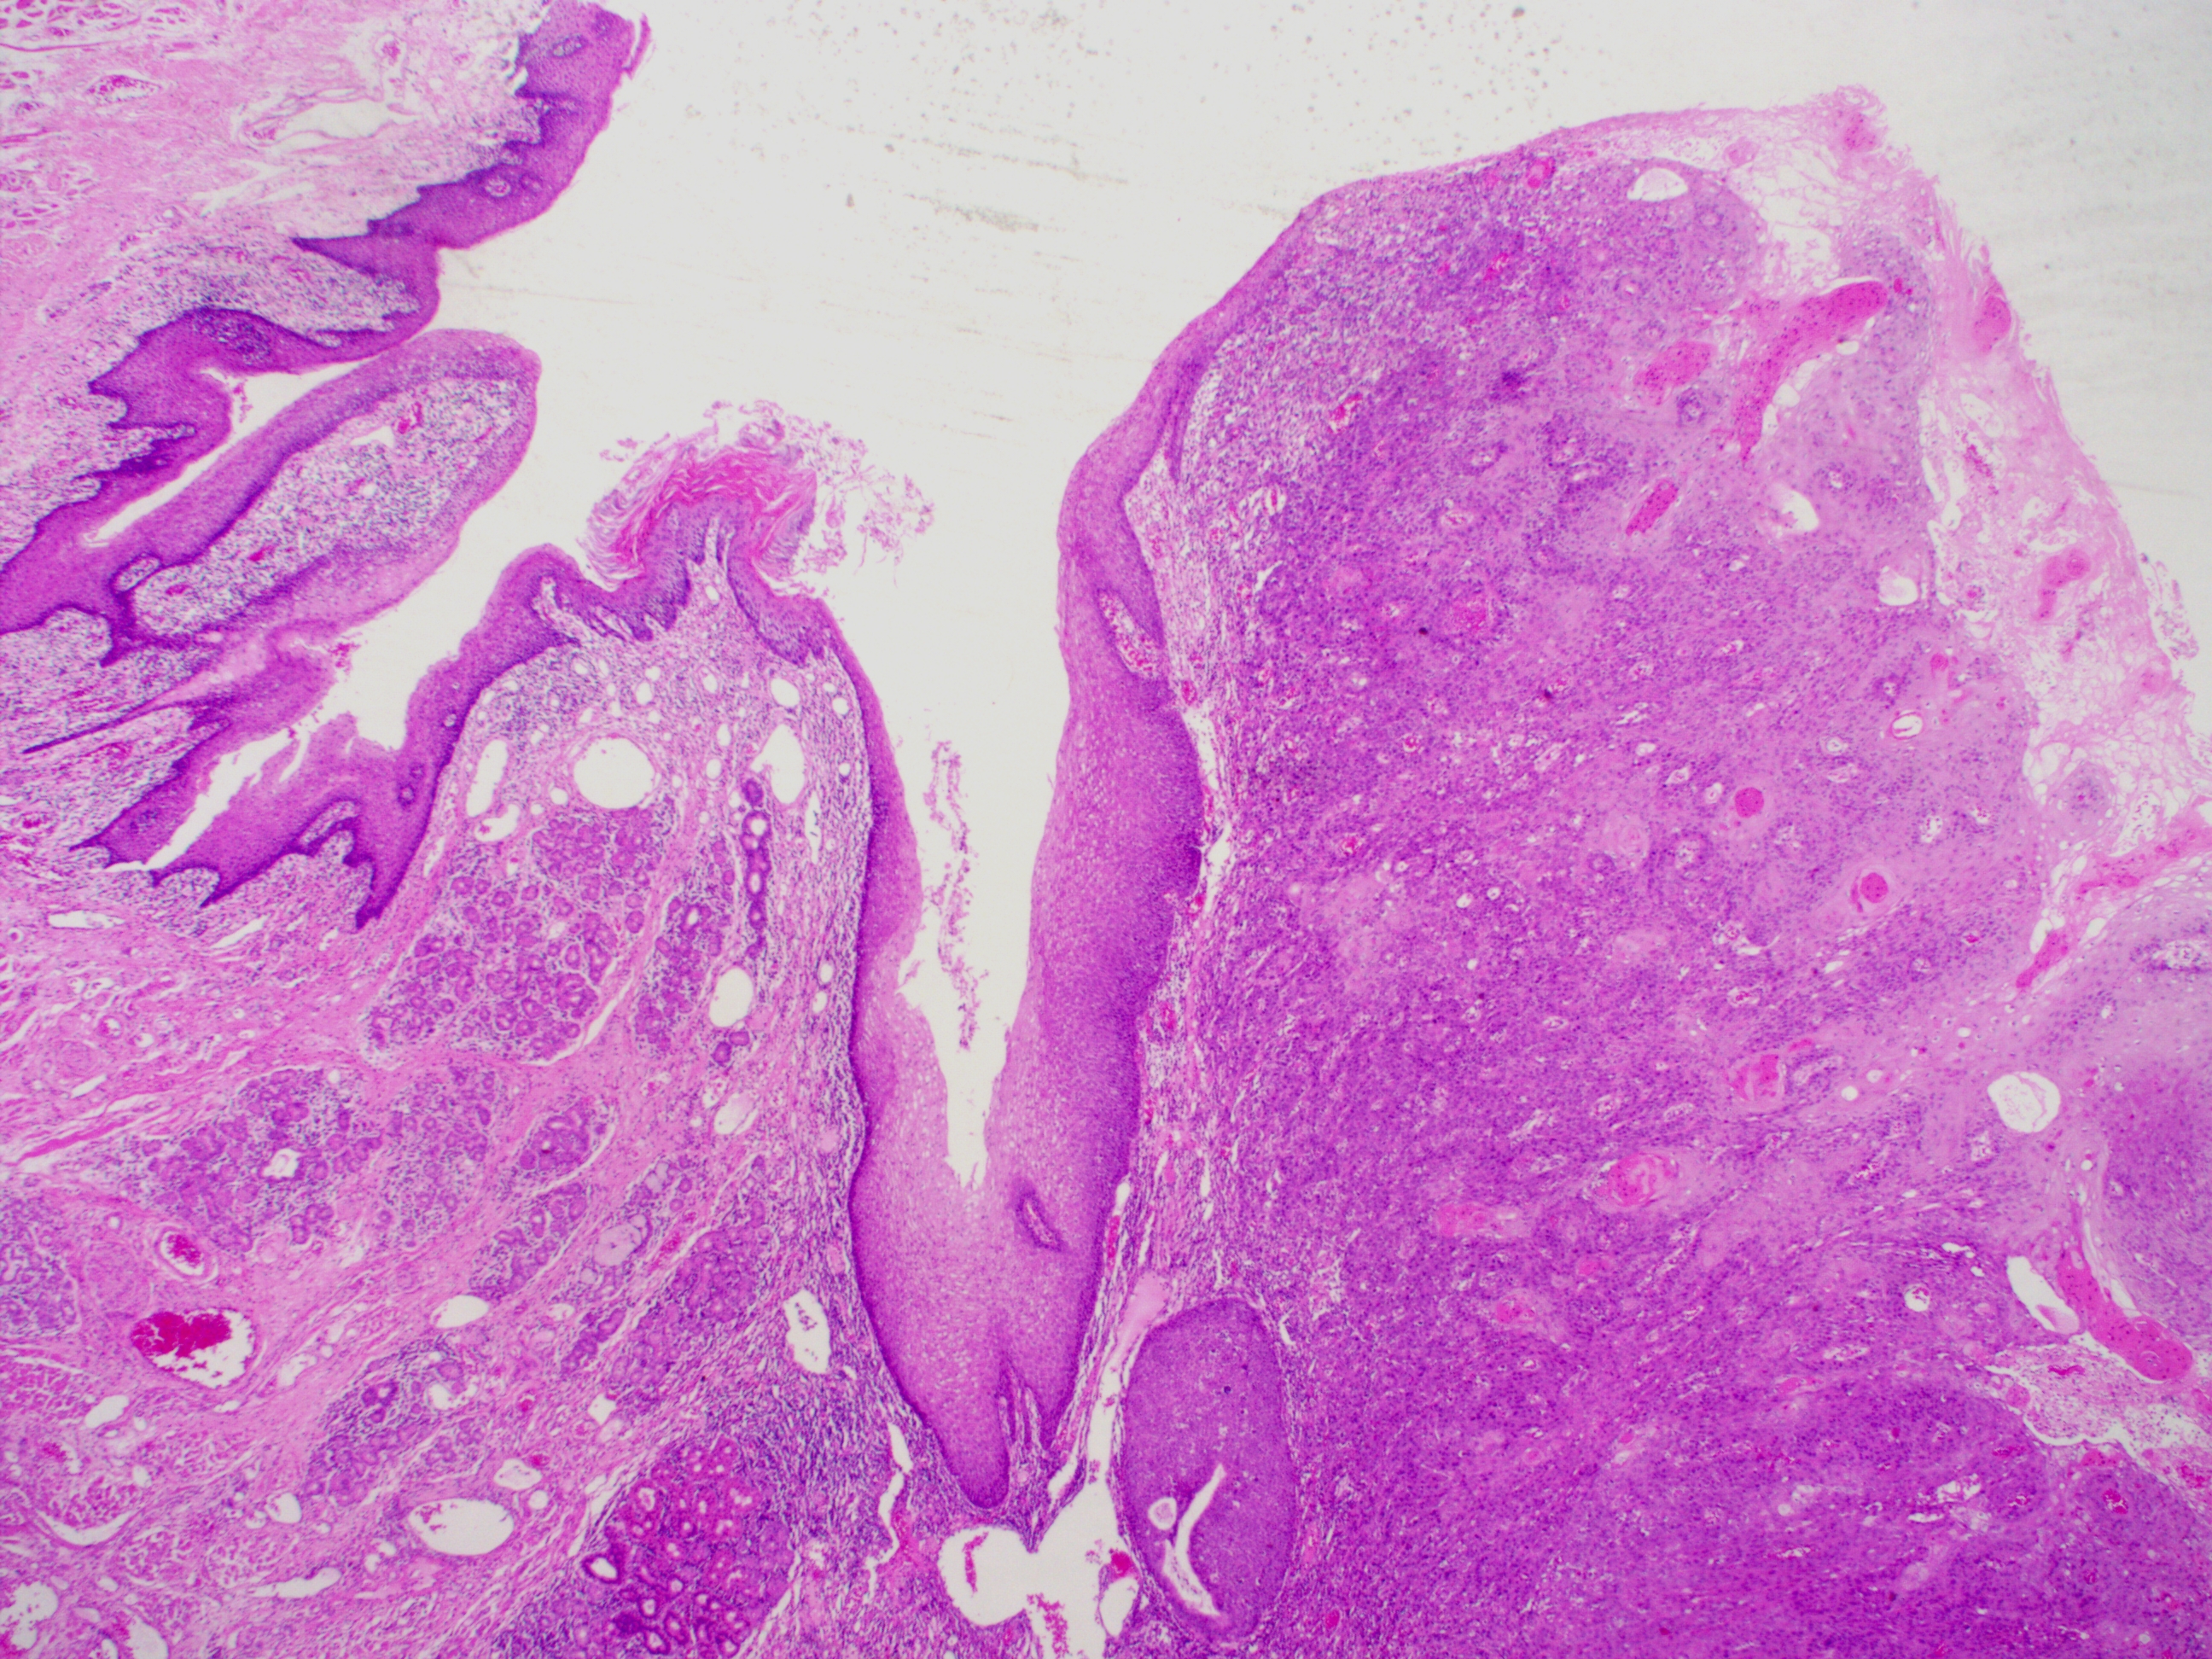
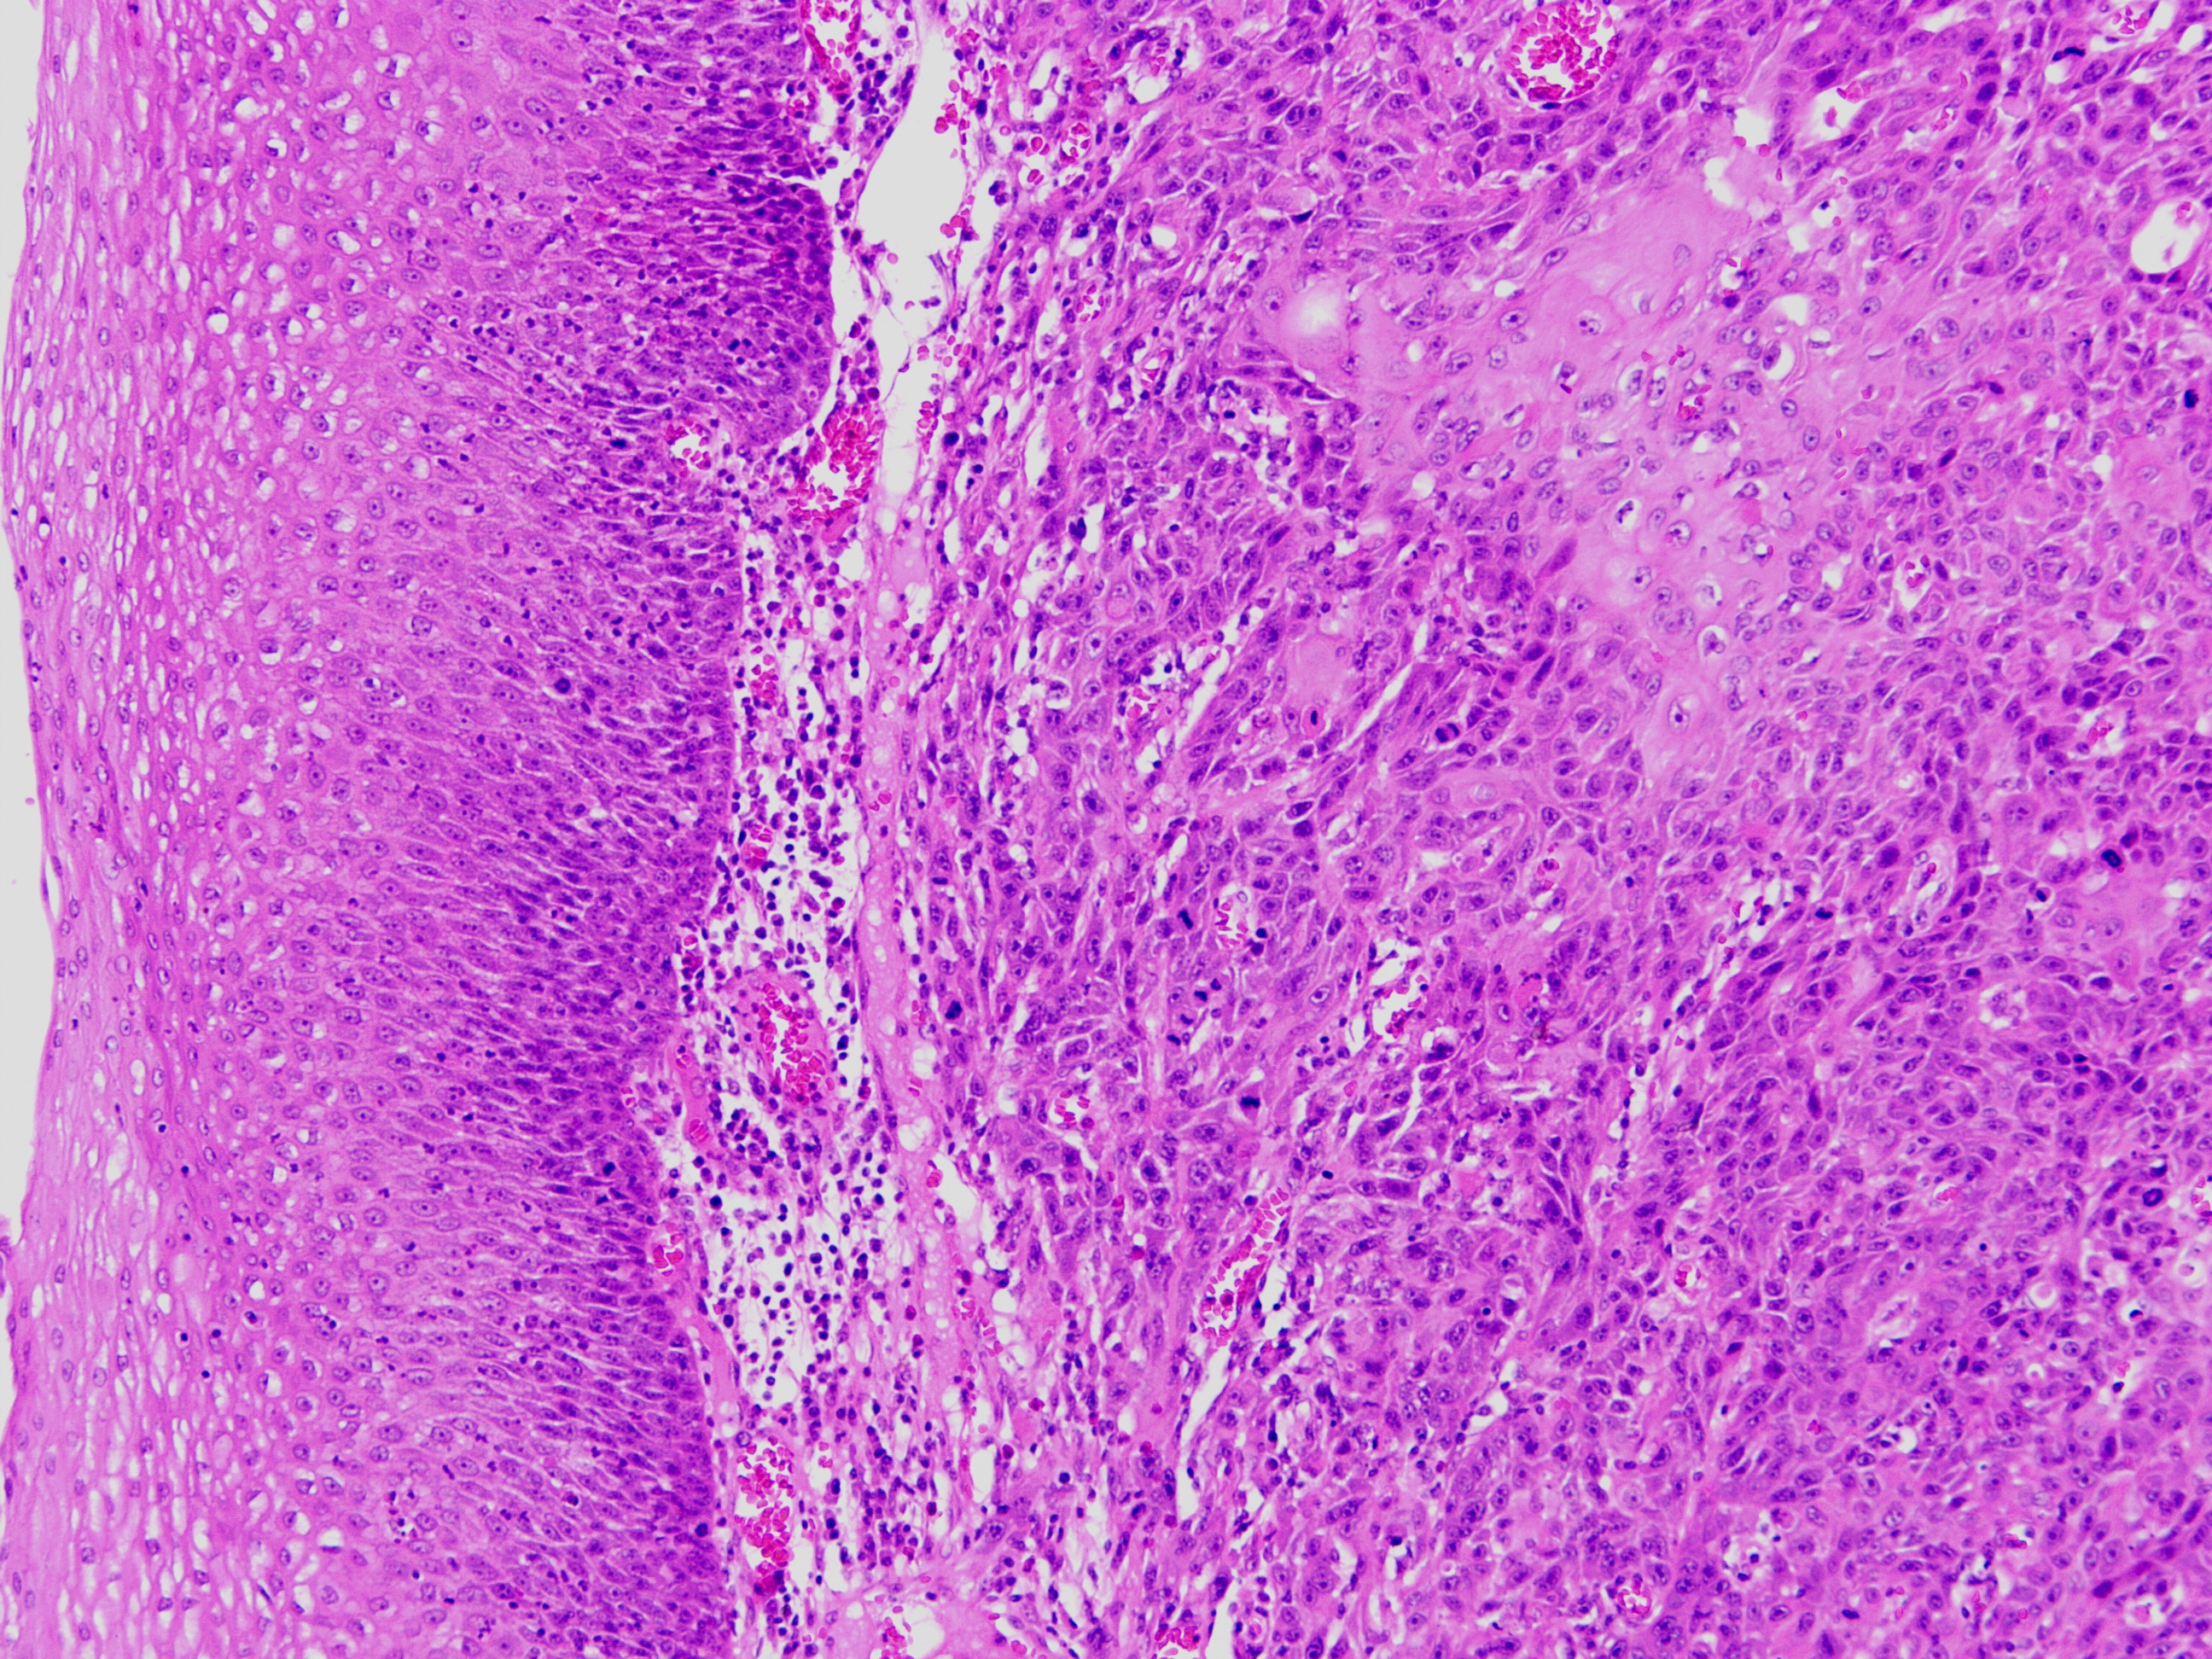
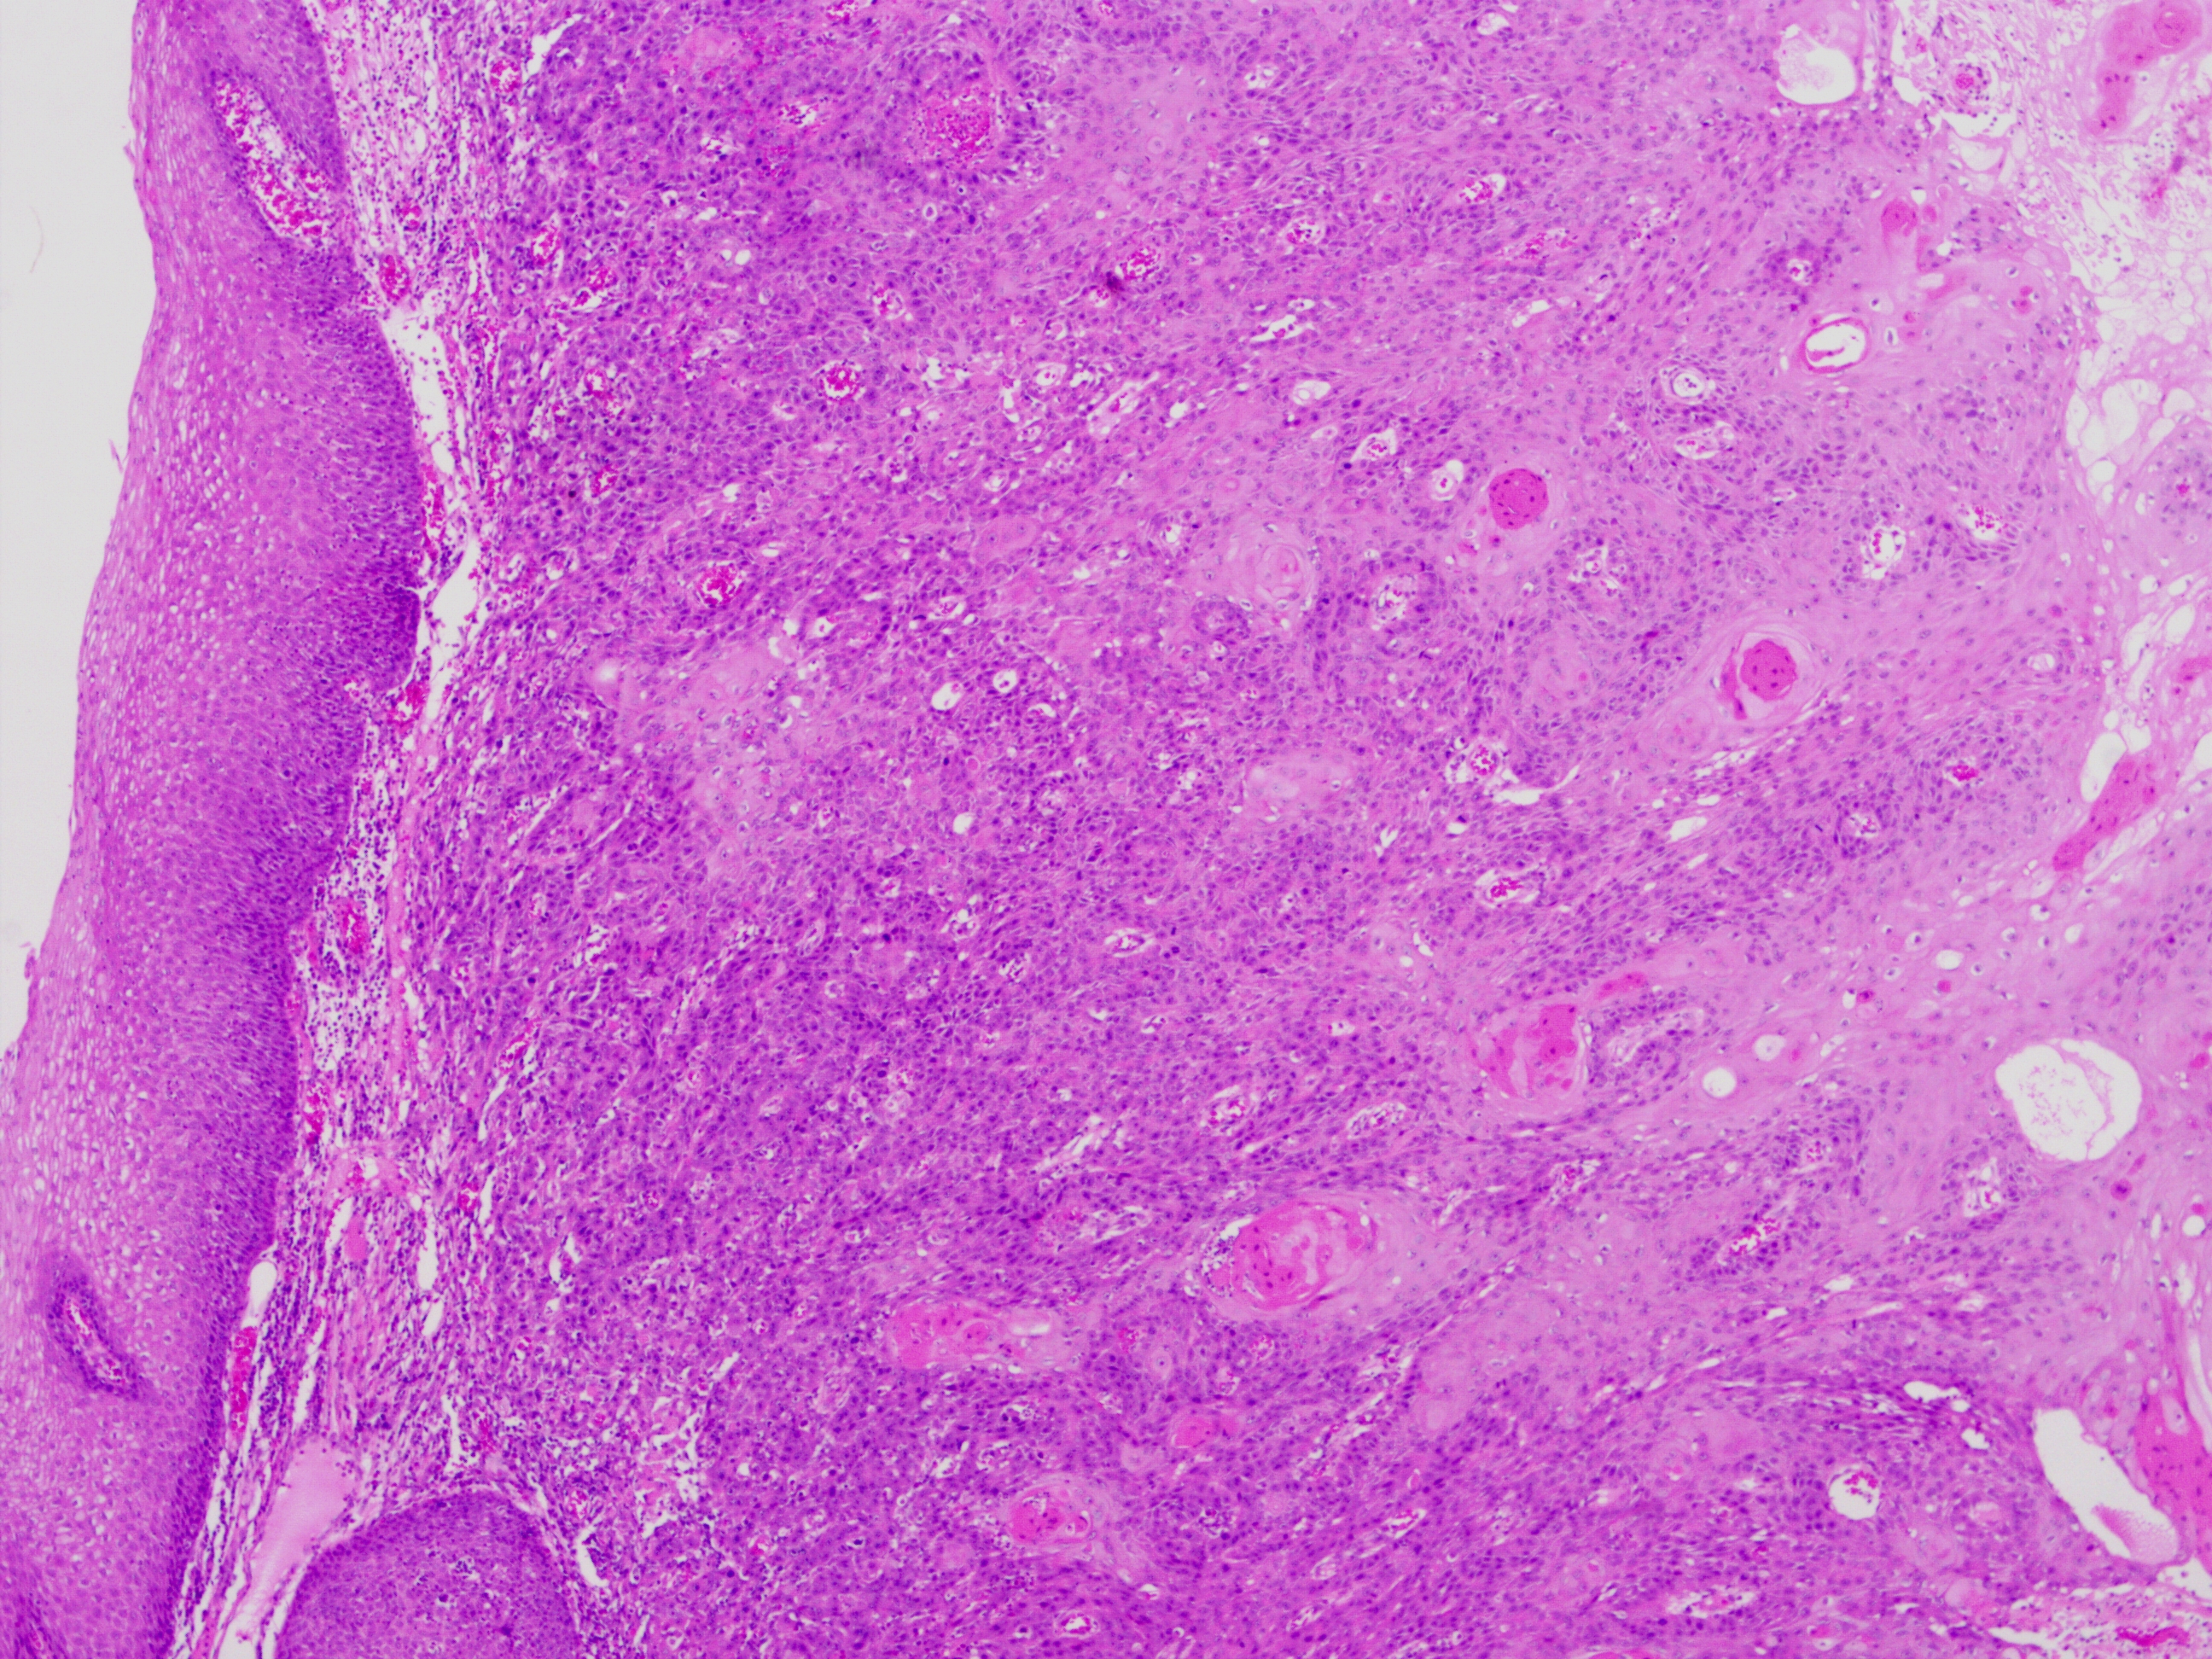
Histology of a lesion of the tongue (H&E). The pathologist photographed the tumor with objectives of 2×, 10× and 4×, in that order.
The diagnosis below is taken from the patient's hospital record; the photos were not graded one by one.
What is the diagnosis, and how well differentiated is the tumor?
Poorly differentiated oral squamous cell carcinoma.